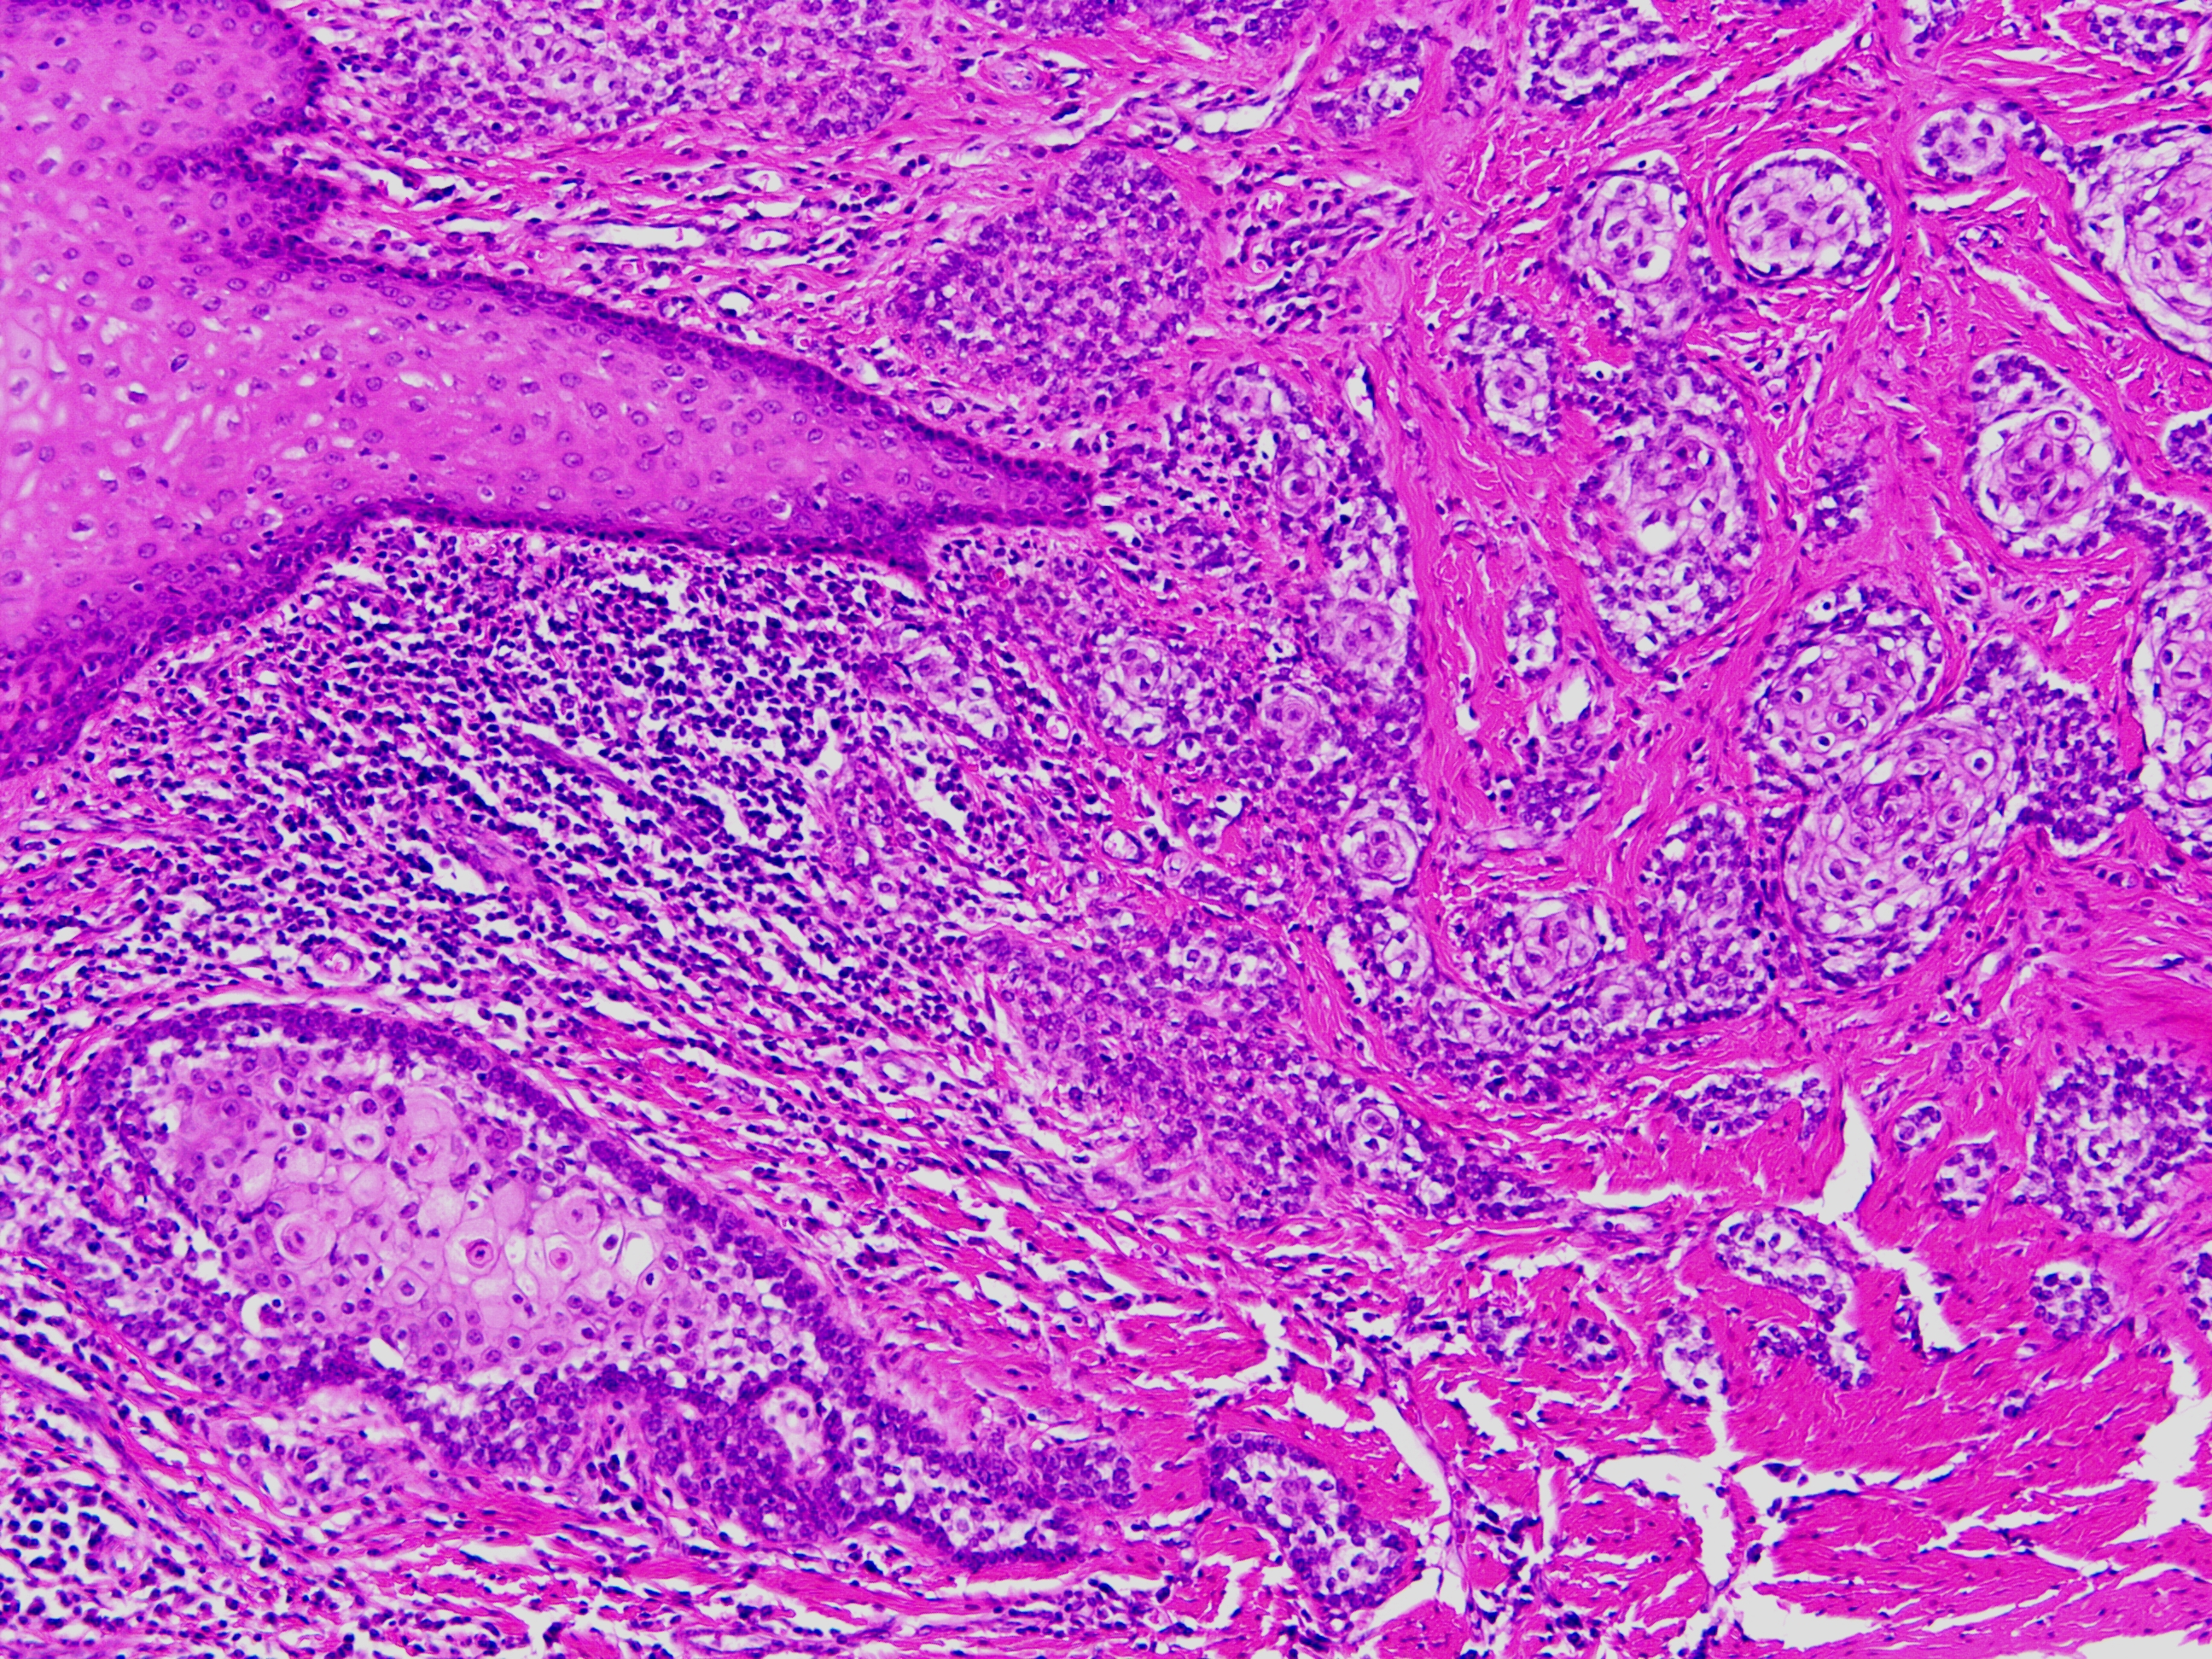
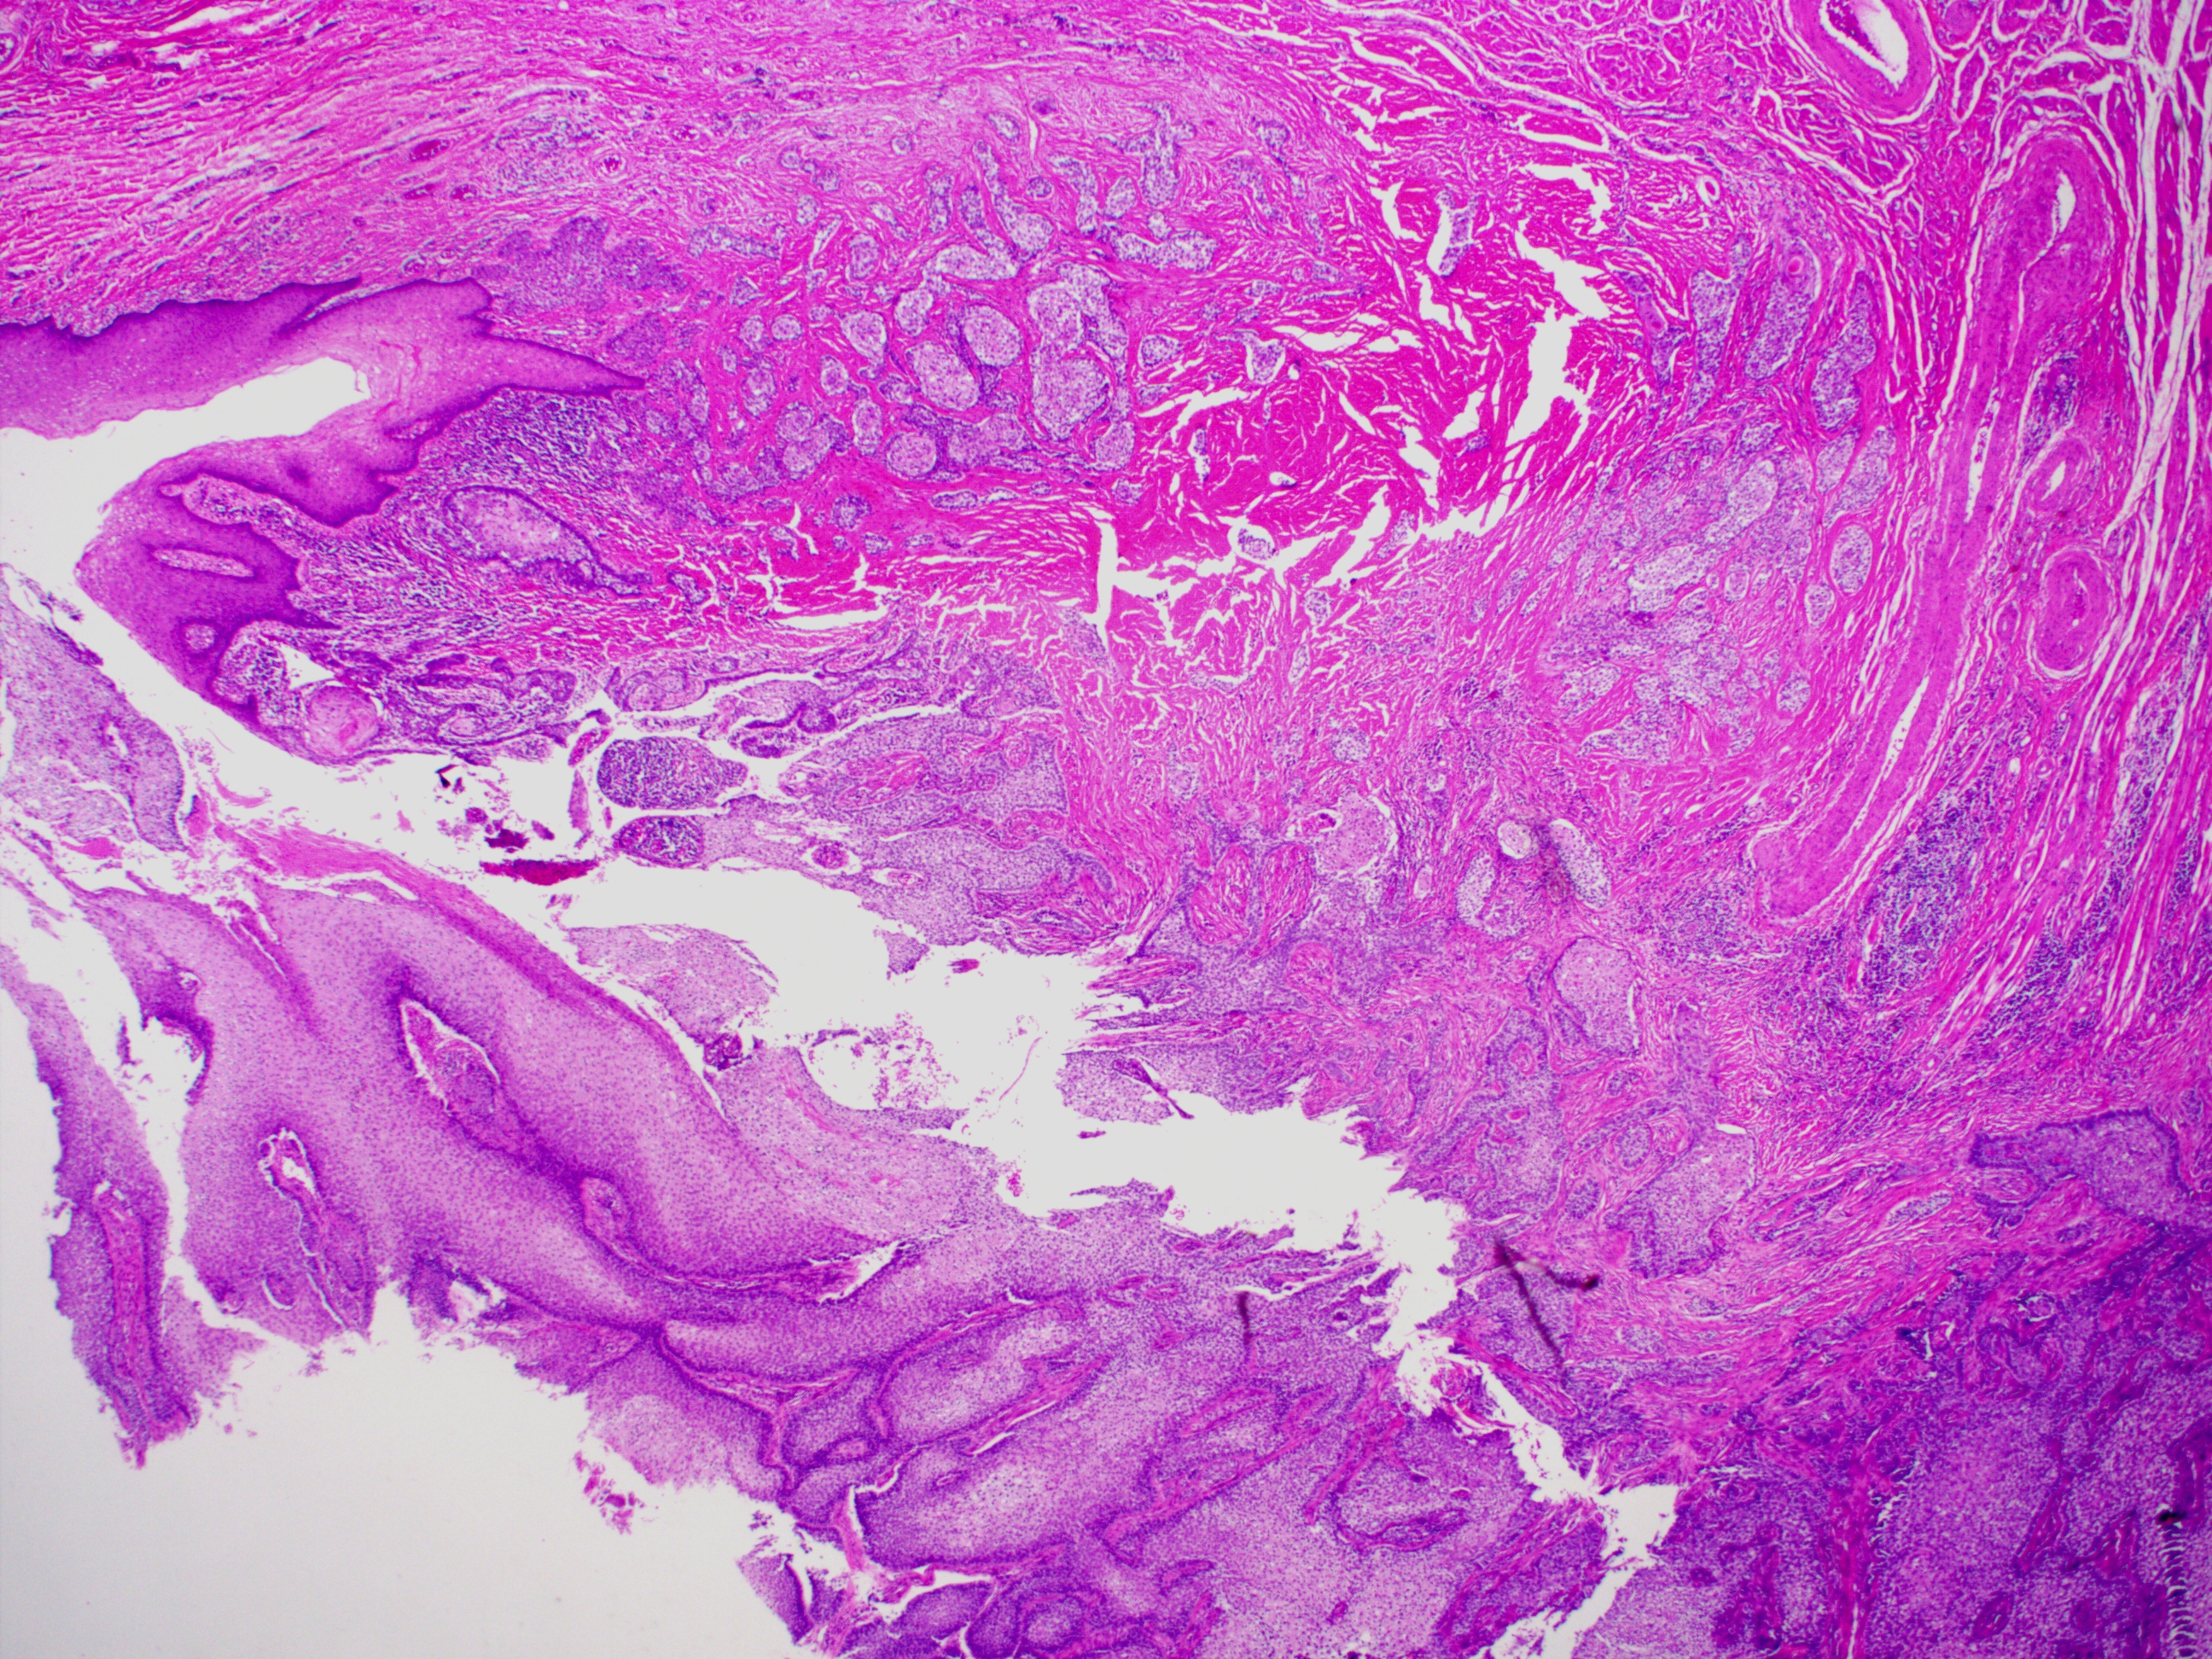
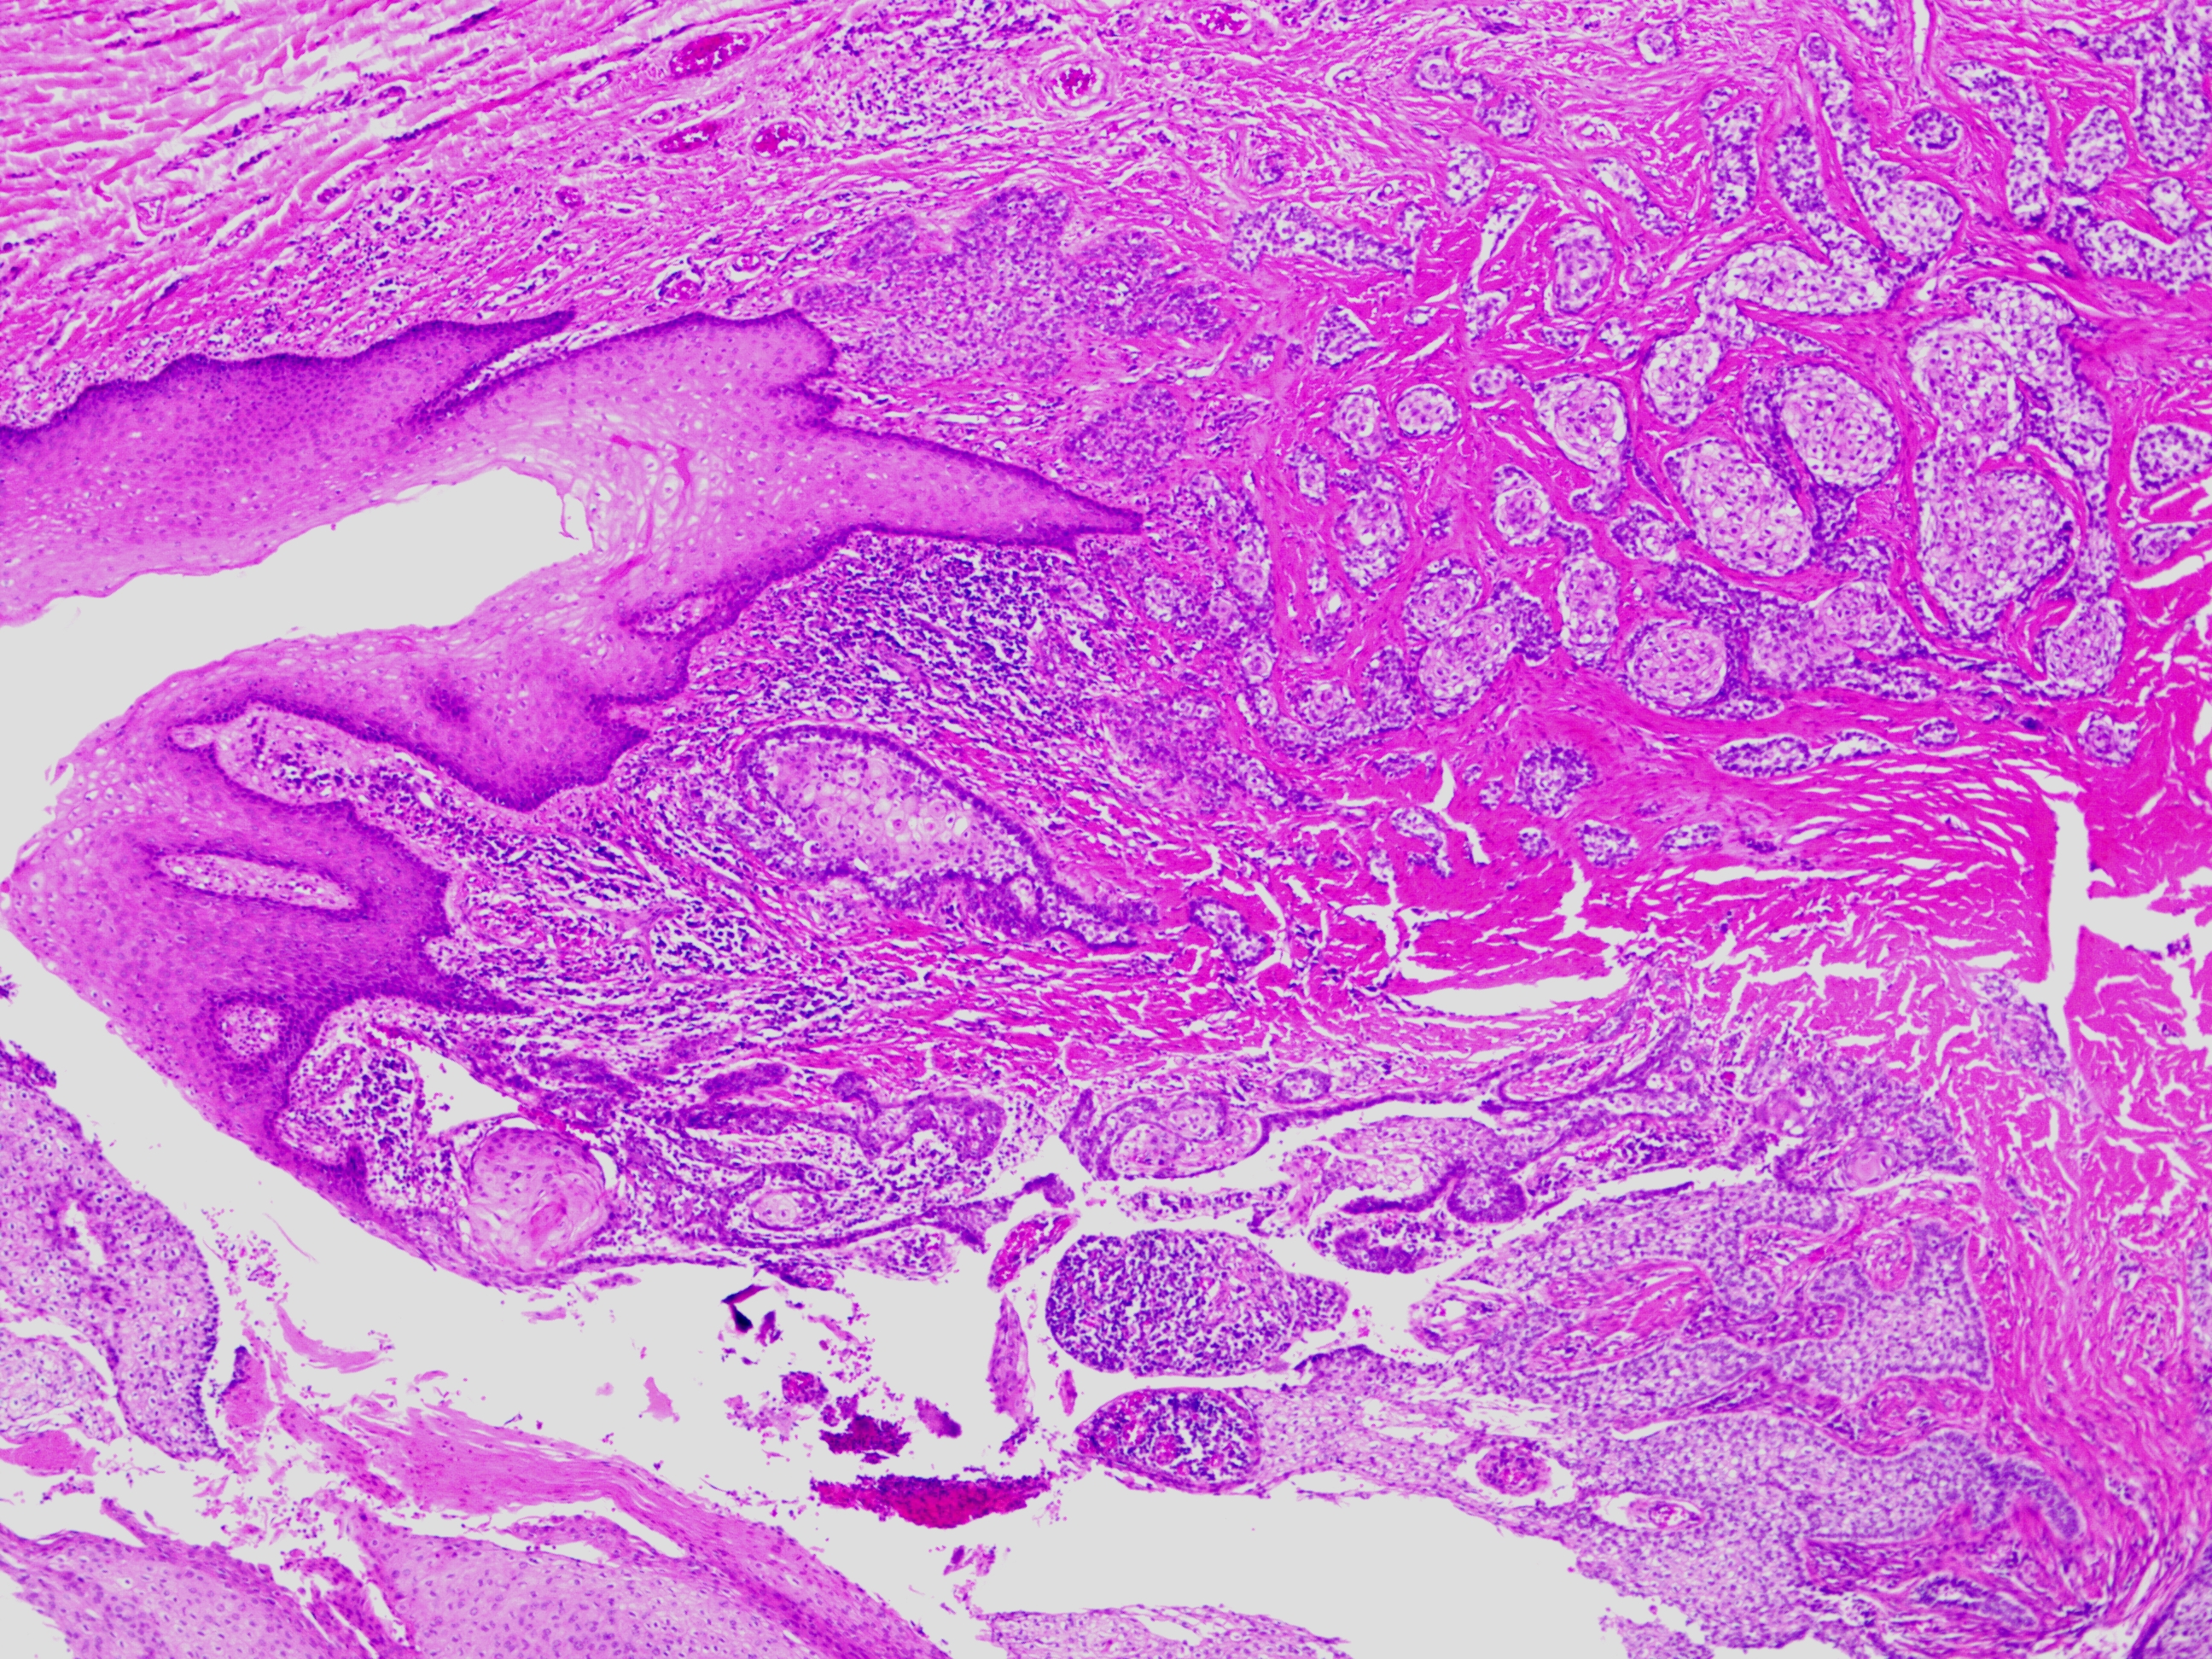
Histology of a lesion of the gingiva or jaw (H&E). The pathologist photographed the lesion at ×100, ×20 and ×40, in that order.
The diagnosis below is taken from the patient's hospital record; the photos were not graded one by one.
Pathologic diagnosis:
Oral squamous cell carcinoma, moderately differentiated.